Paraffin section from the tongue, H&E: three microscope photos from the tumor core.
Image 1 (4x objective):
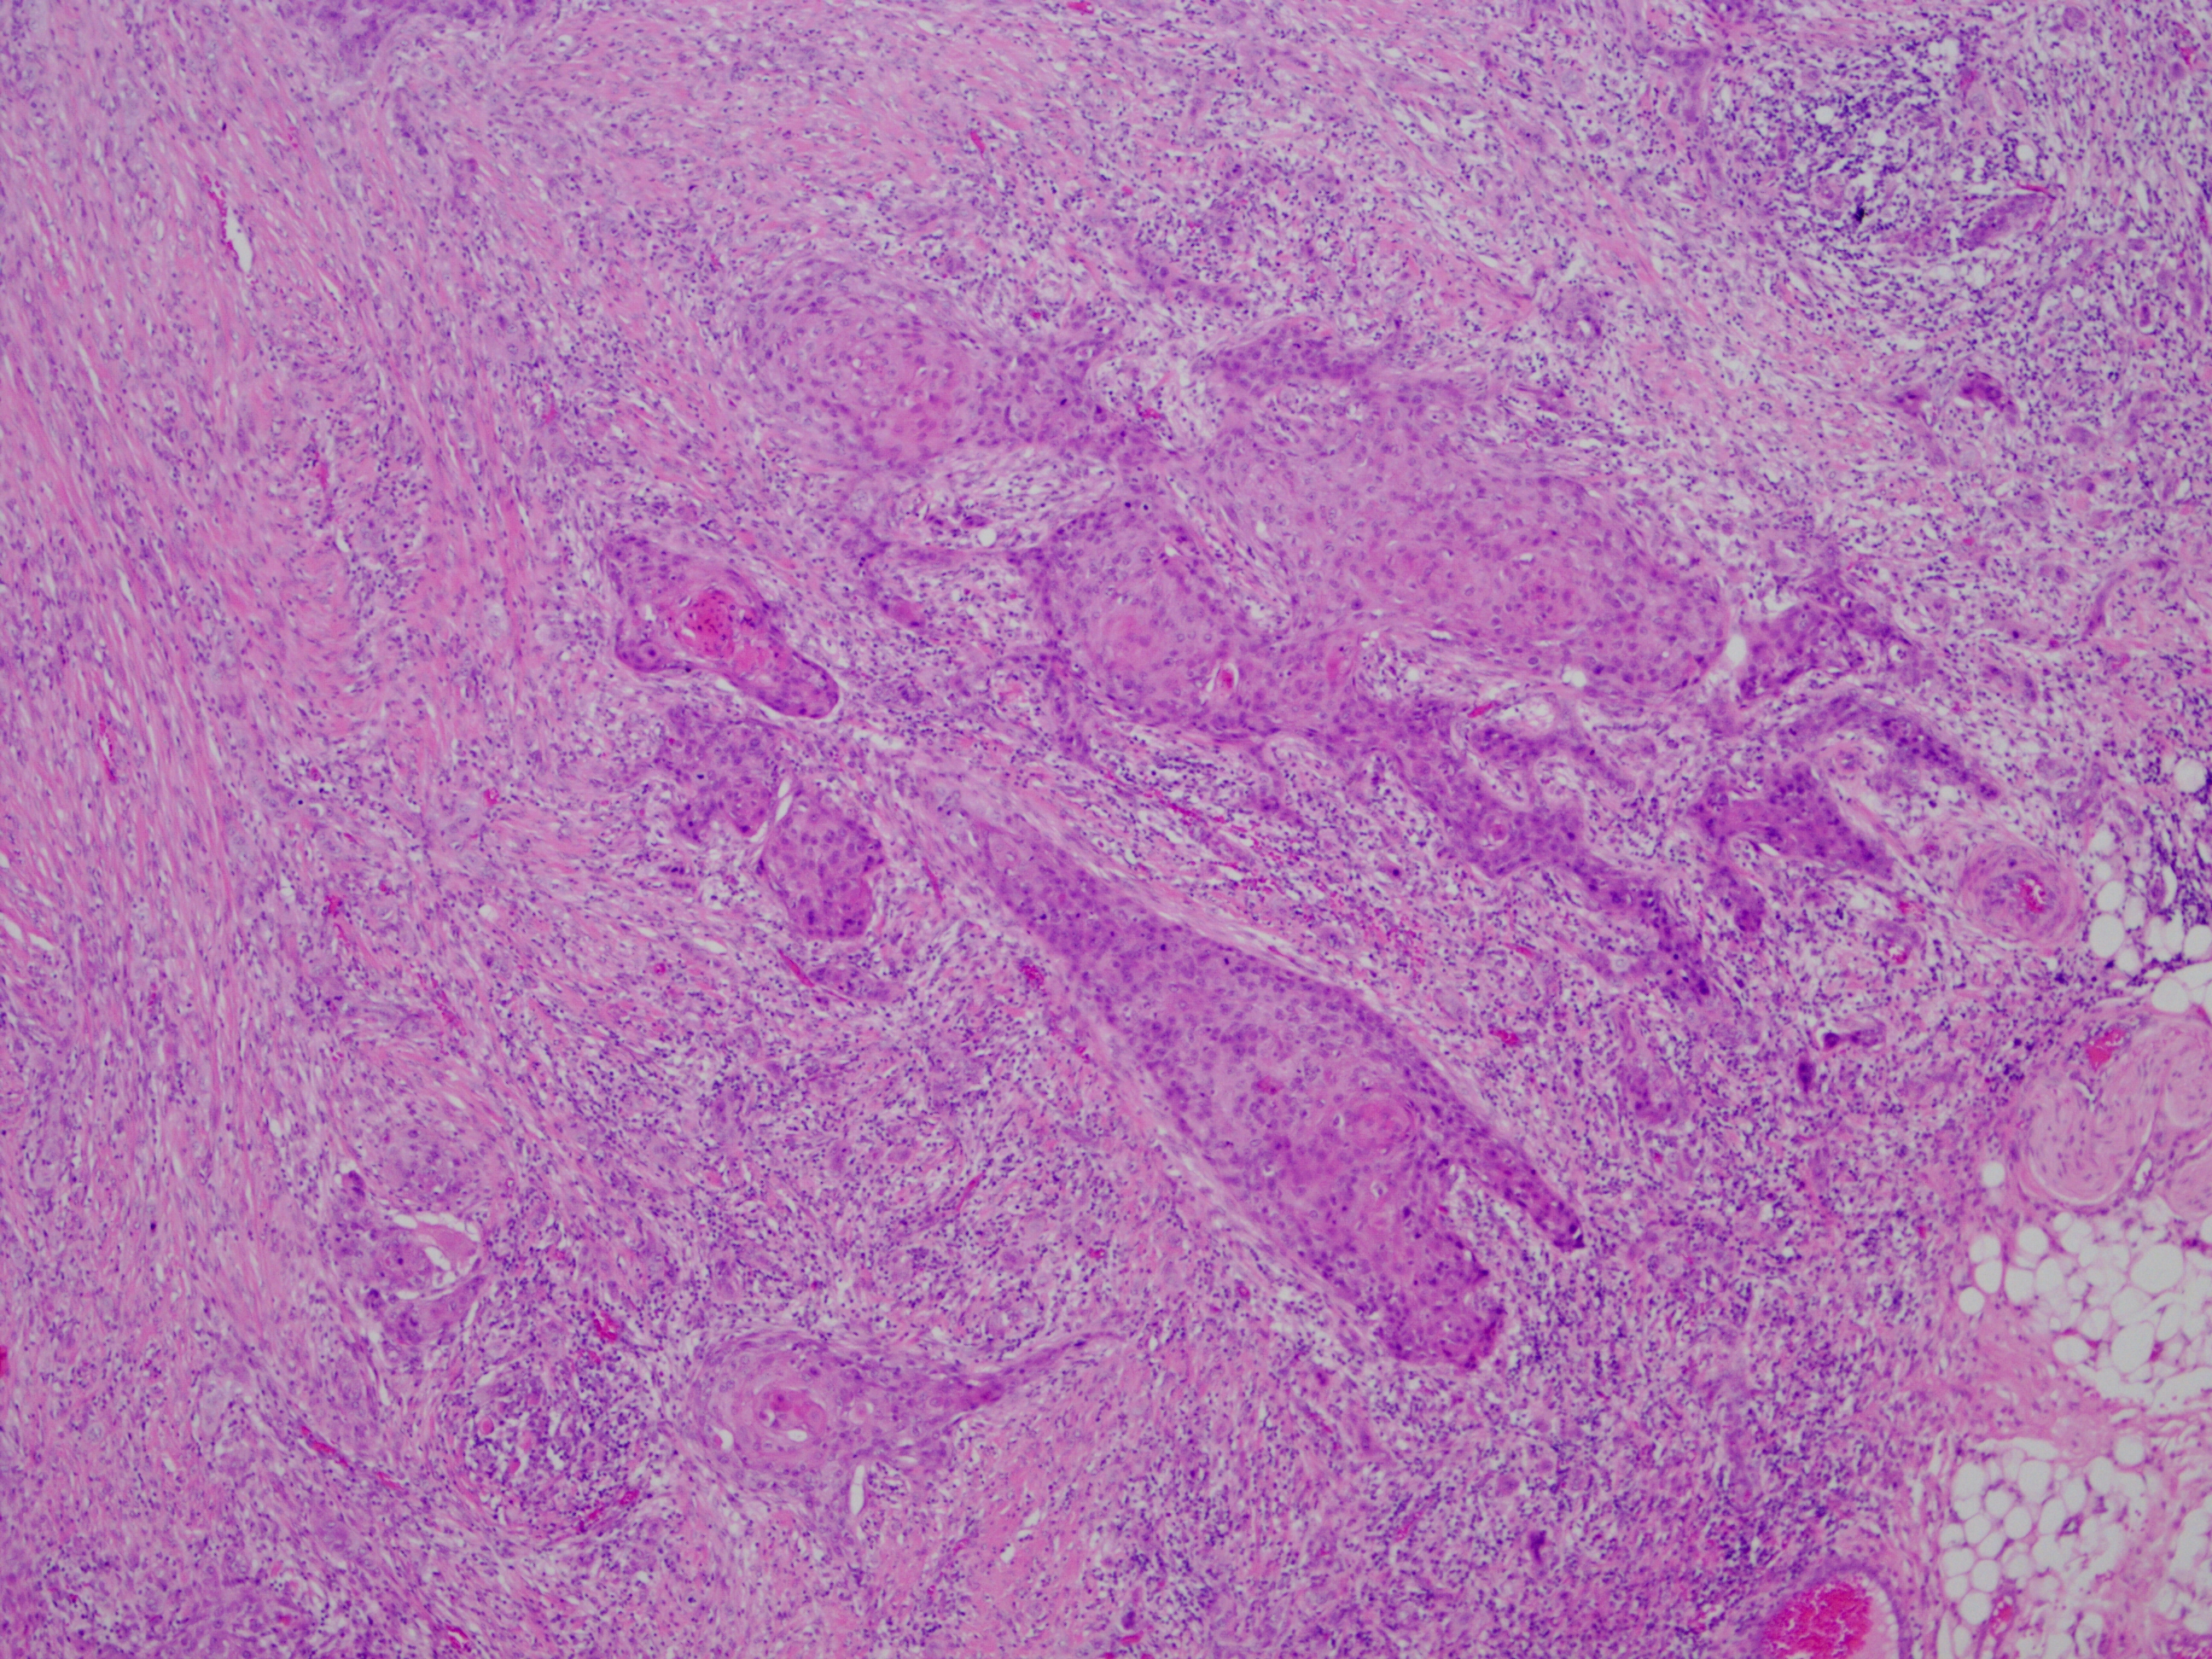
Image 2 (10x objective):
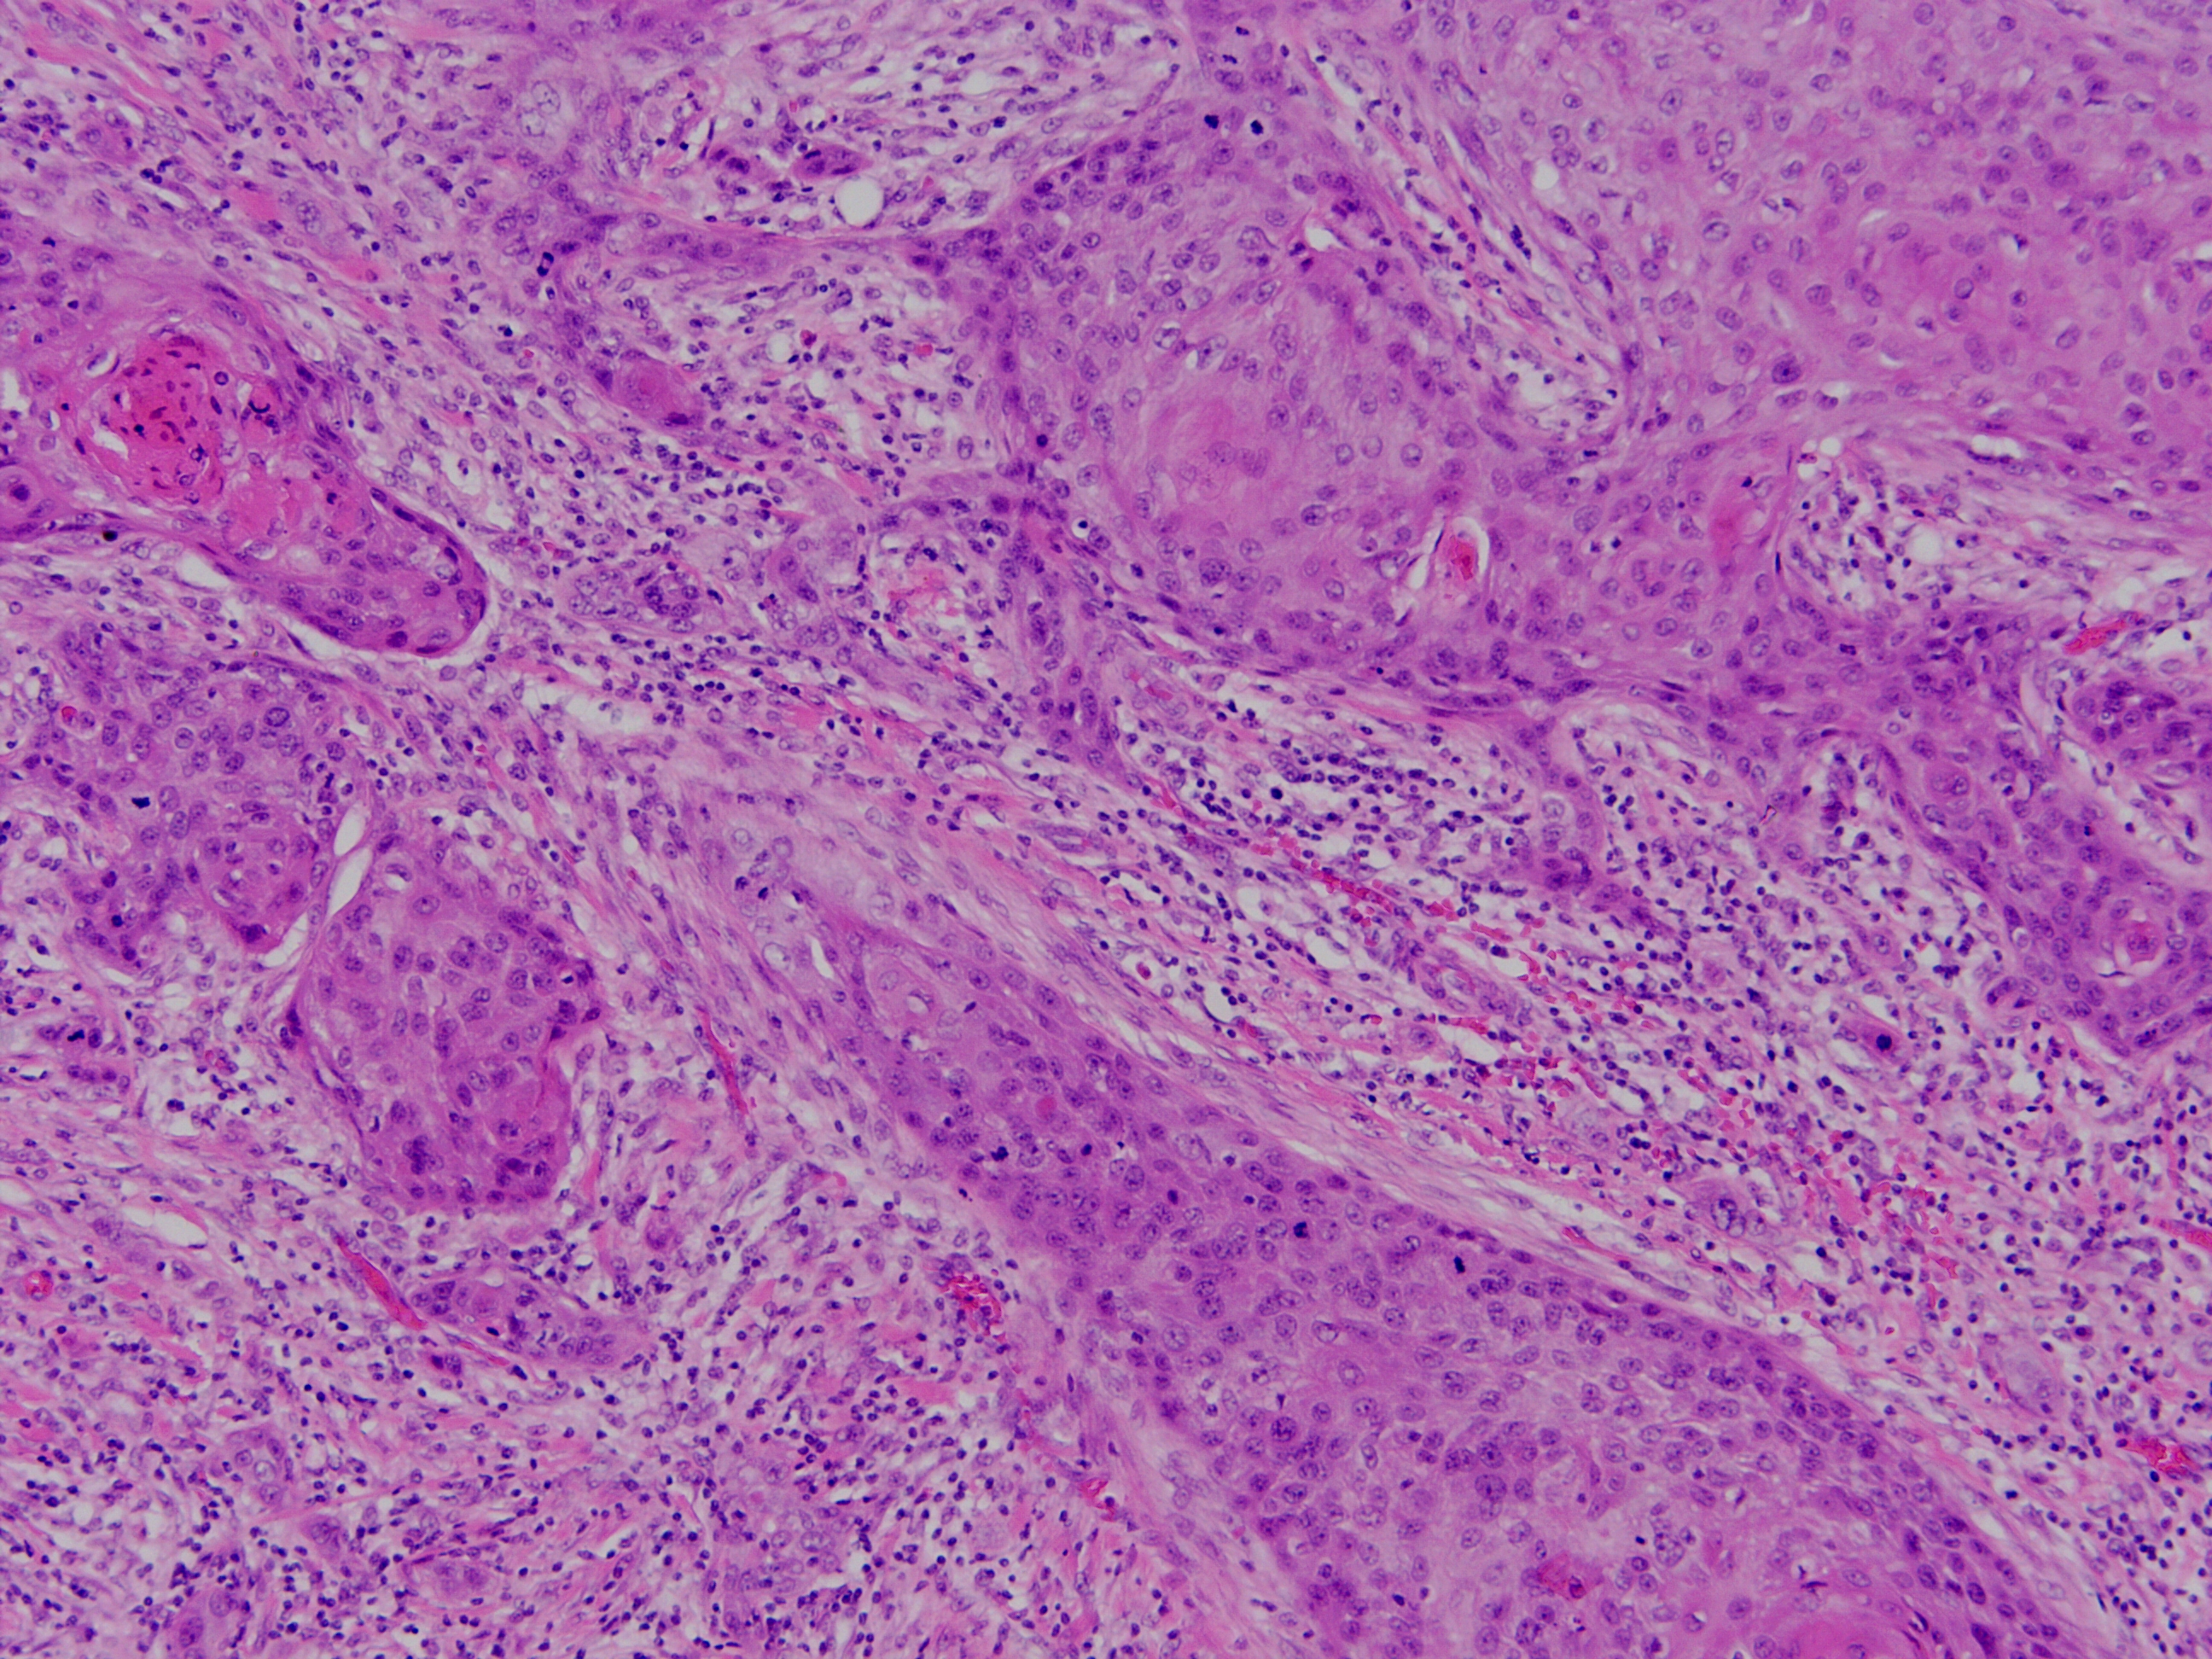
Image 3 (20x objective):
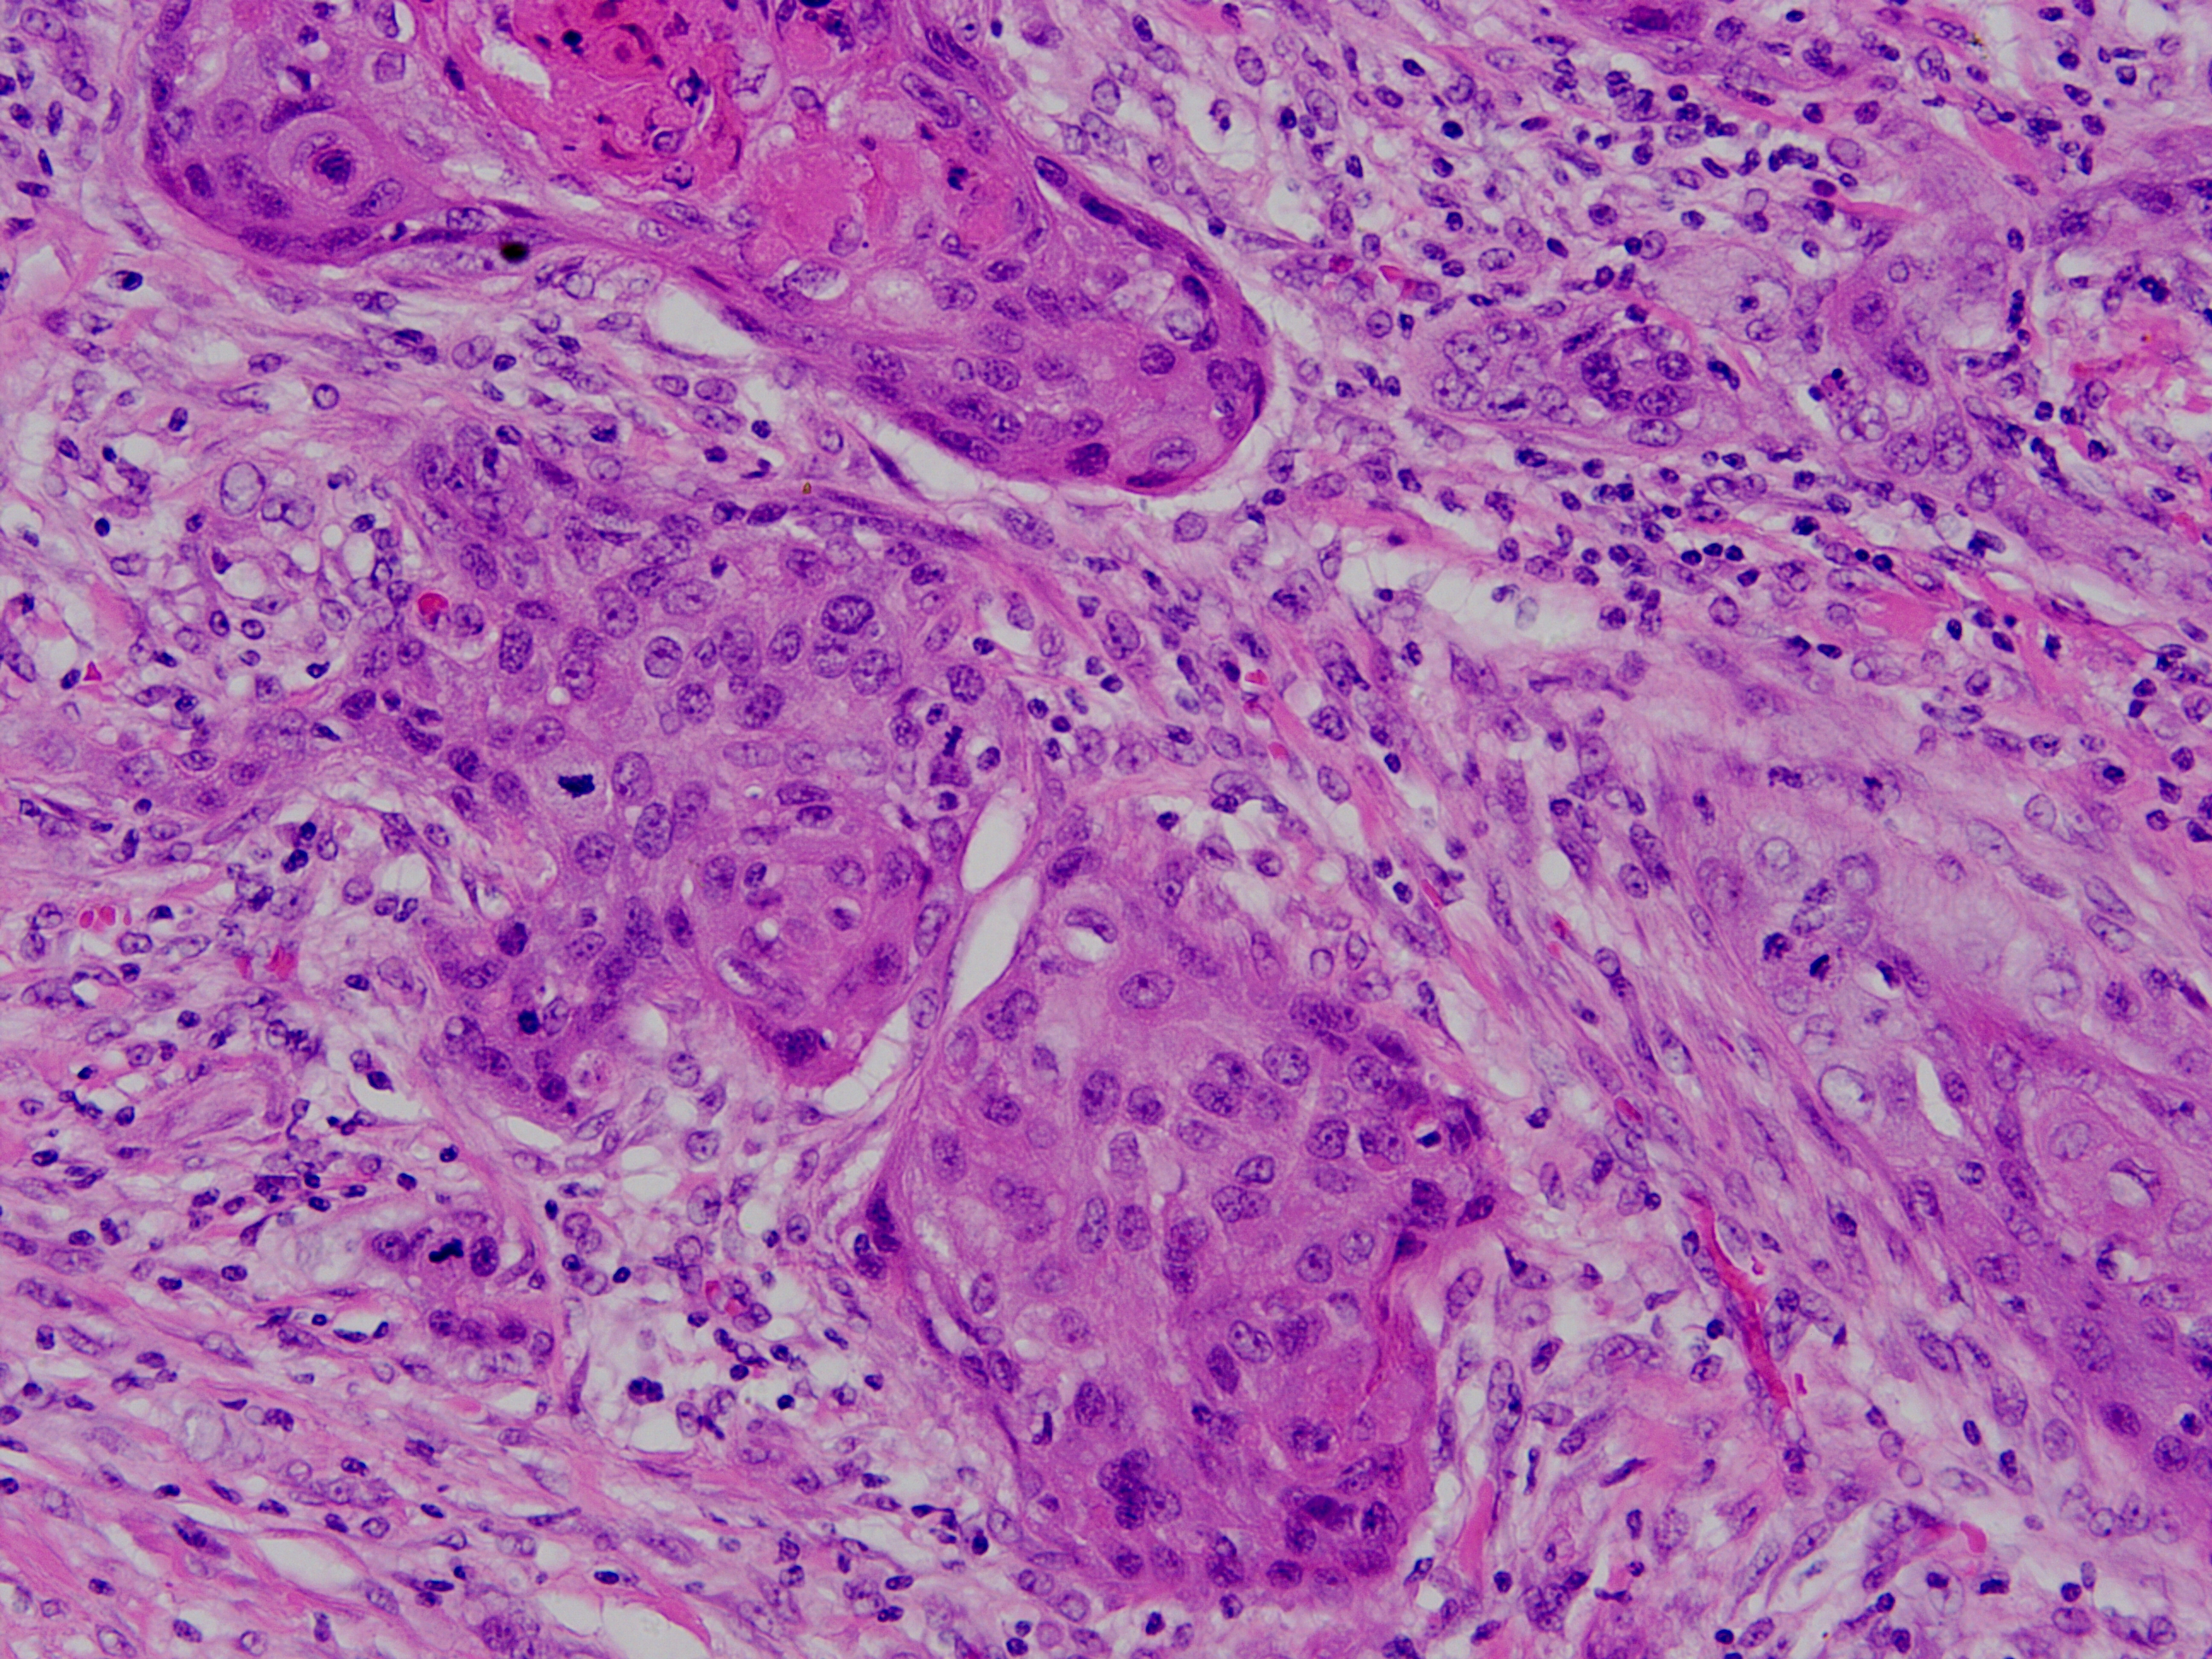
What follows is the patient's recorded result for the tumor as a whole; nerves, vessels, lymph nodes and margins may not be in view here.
Pathology gave a diagnosis of oral squamous cell carcinoma, moderately differentiated. The record also documents perineural invasion (PNI) and metastasis to head and neck lymph nodes. There is no record of vascular invasion. The surgical margin was negative.